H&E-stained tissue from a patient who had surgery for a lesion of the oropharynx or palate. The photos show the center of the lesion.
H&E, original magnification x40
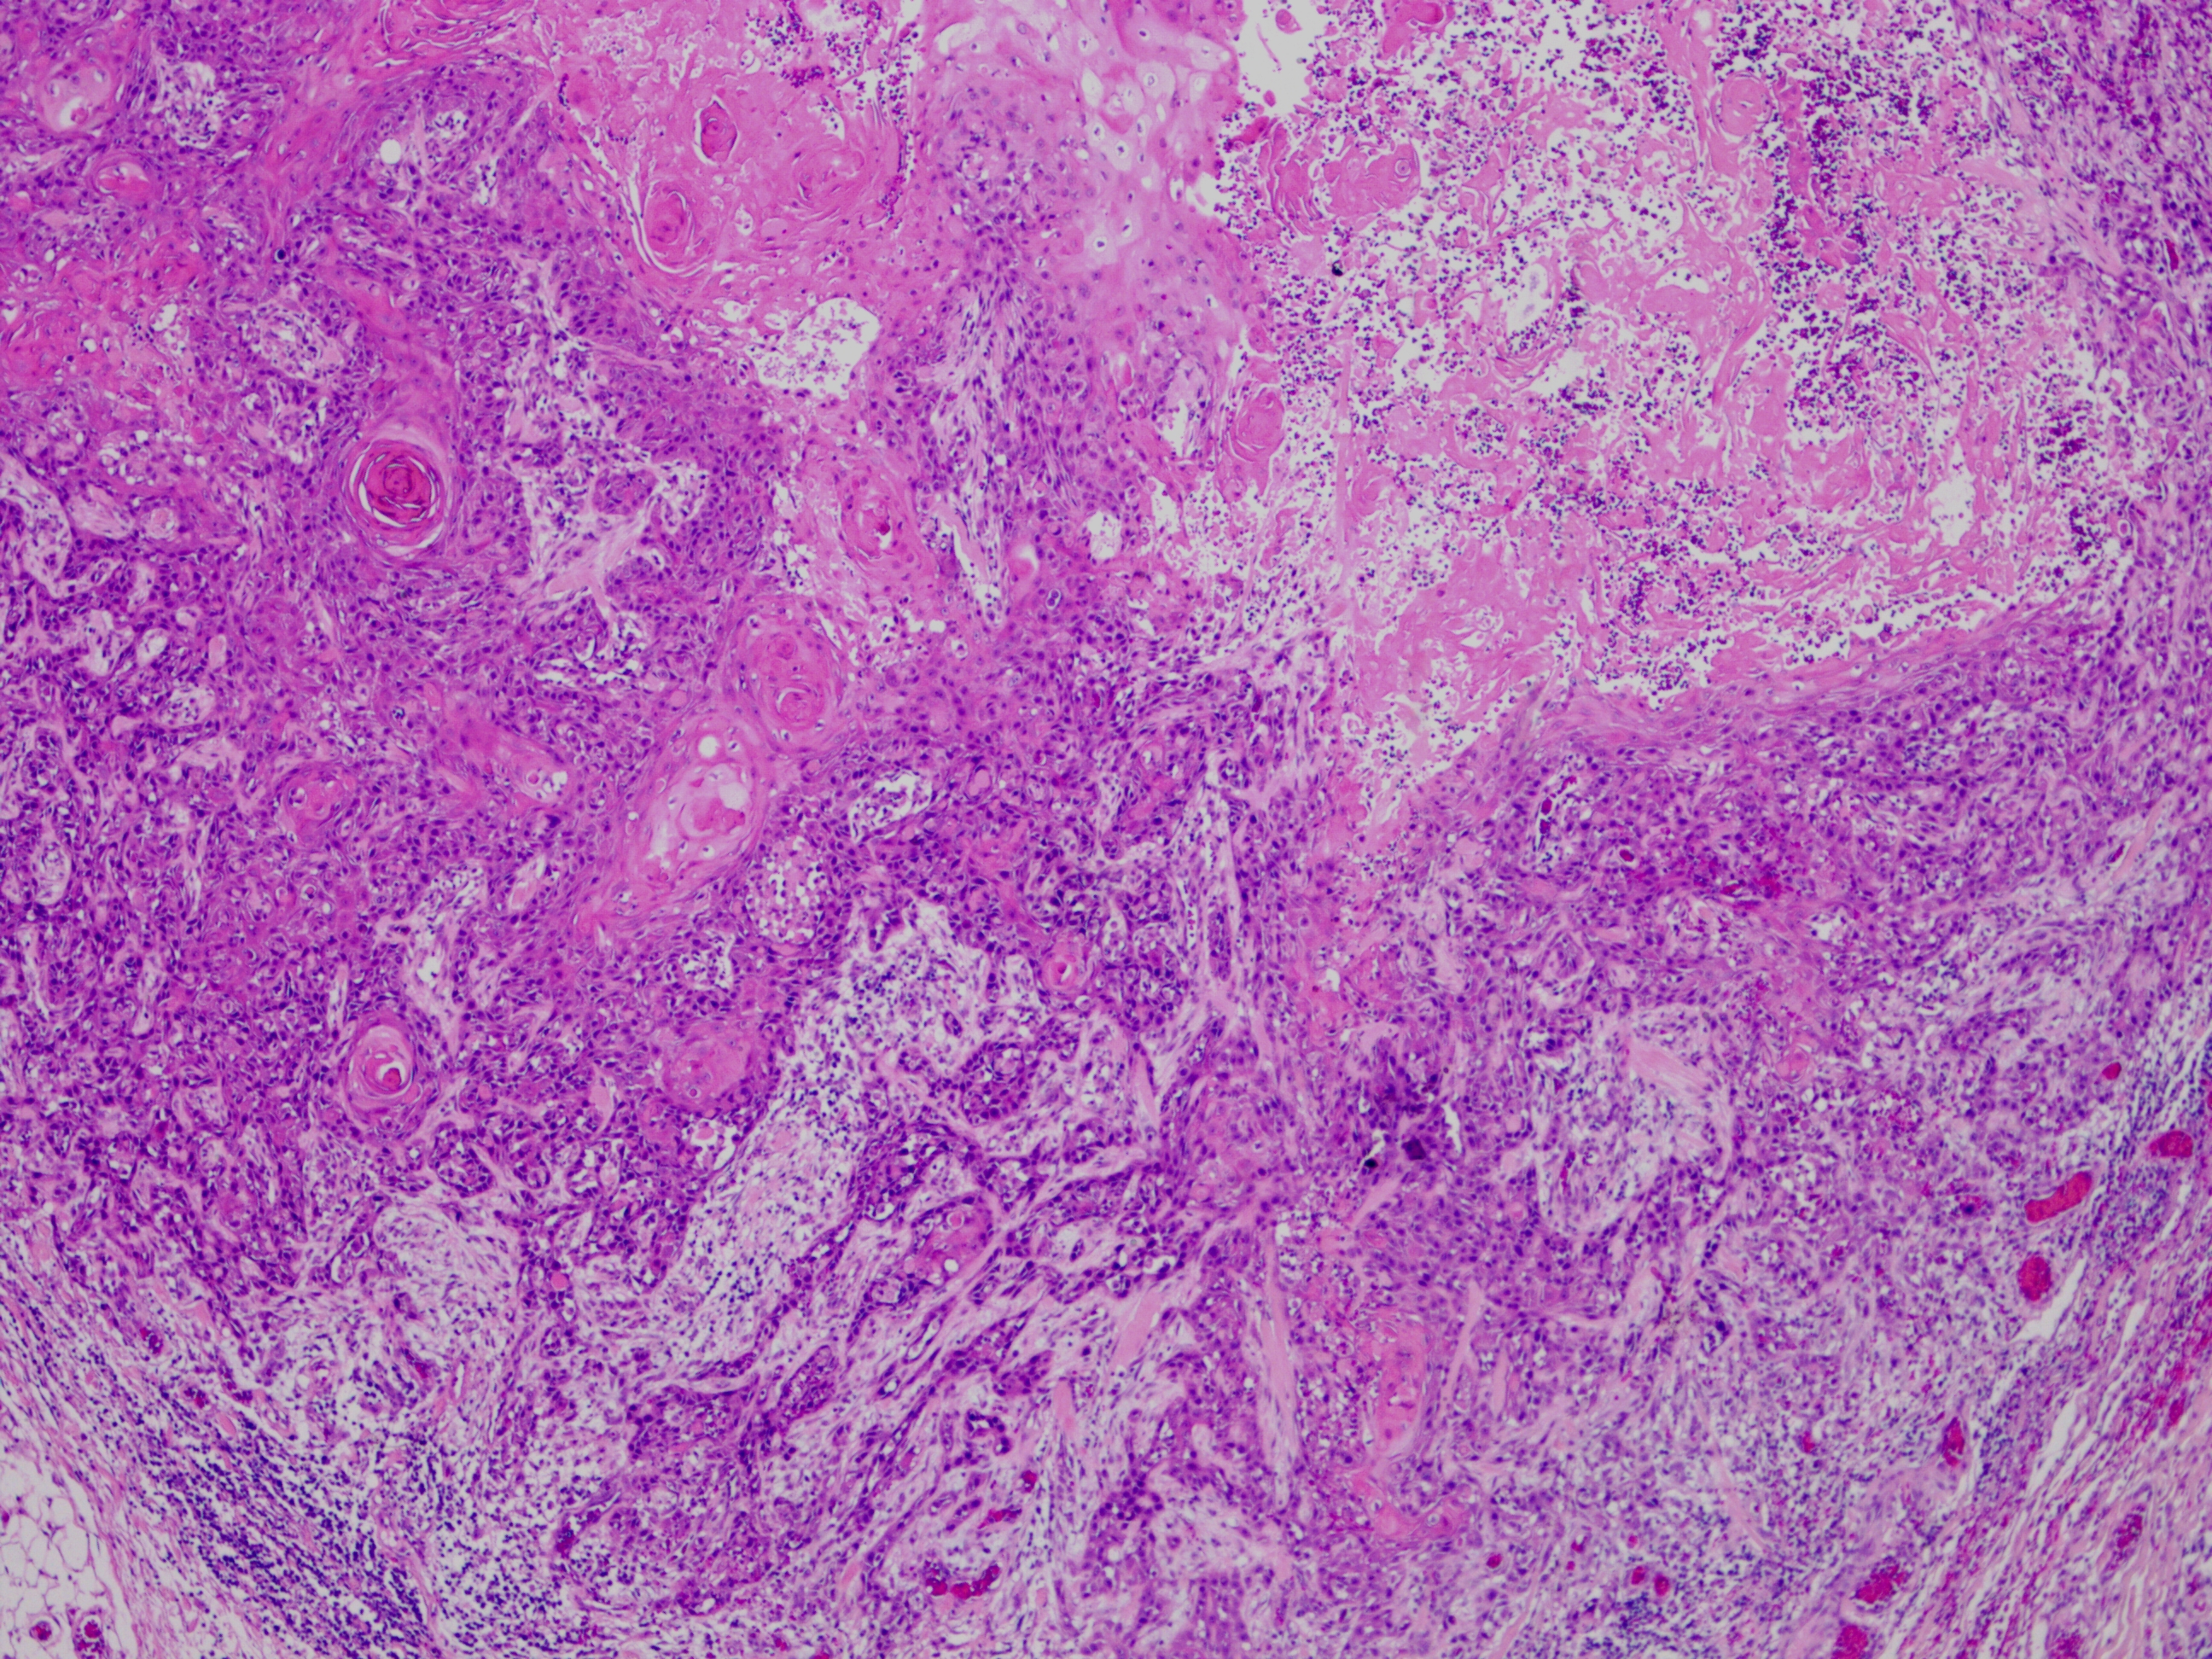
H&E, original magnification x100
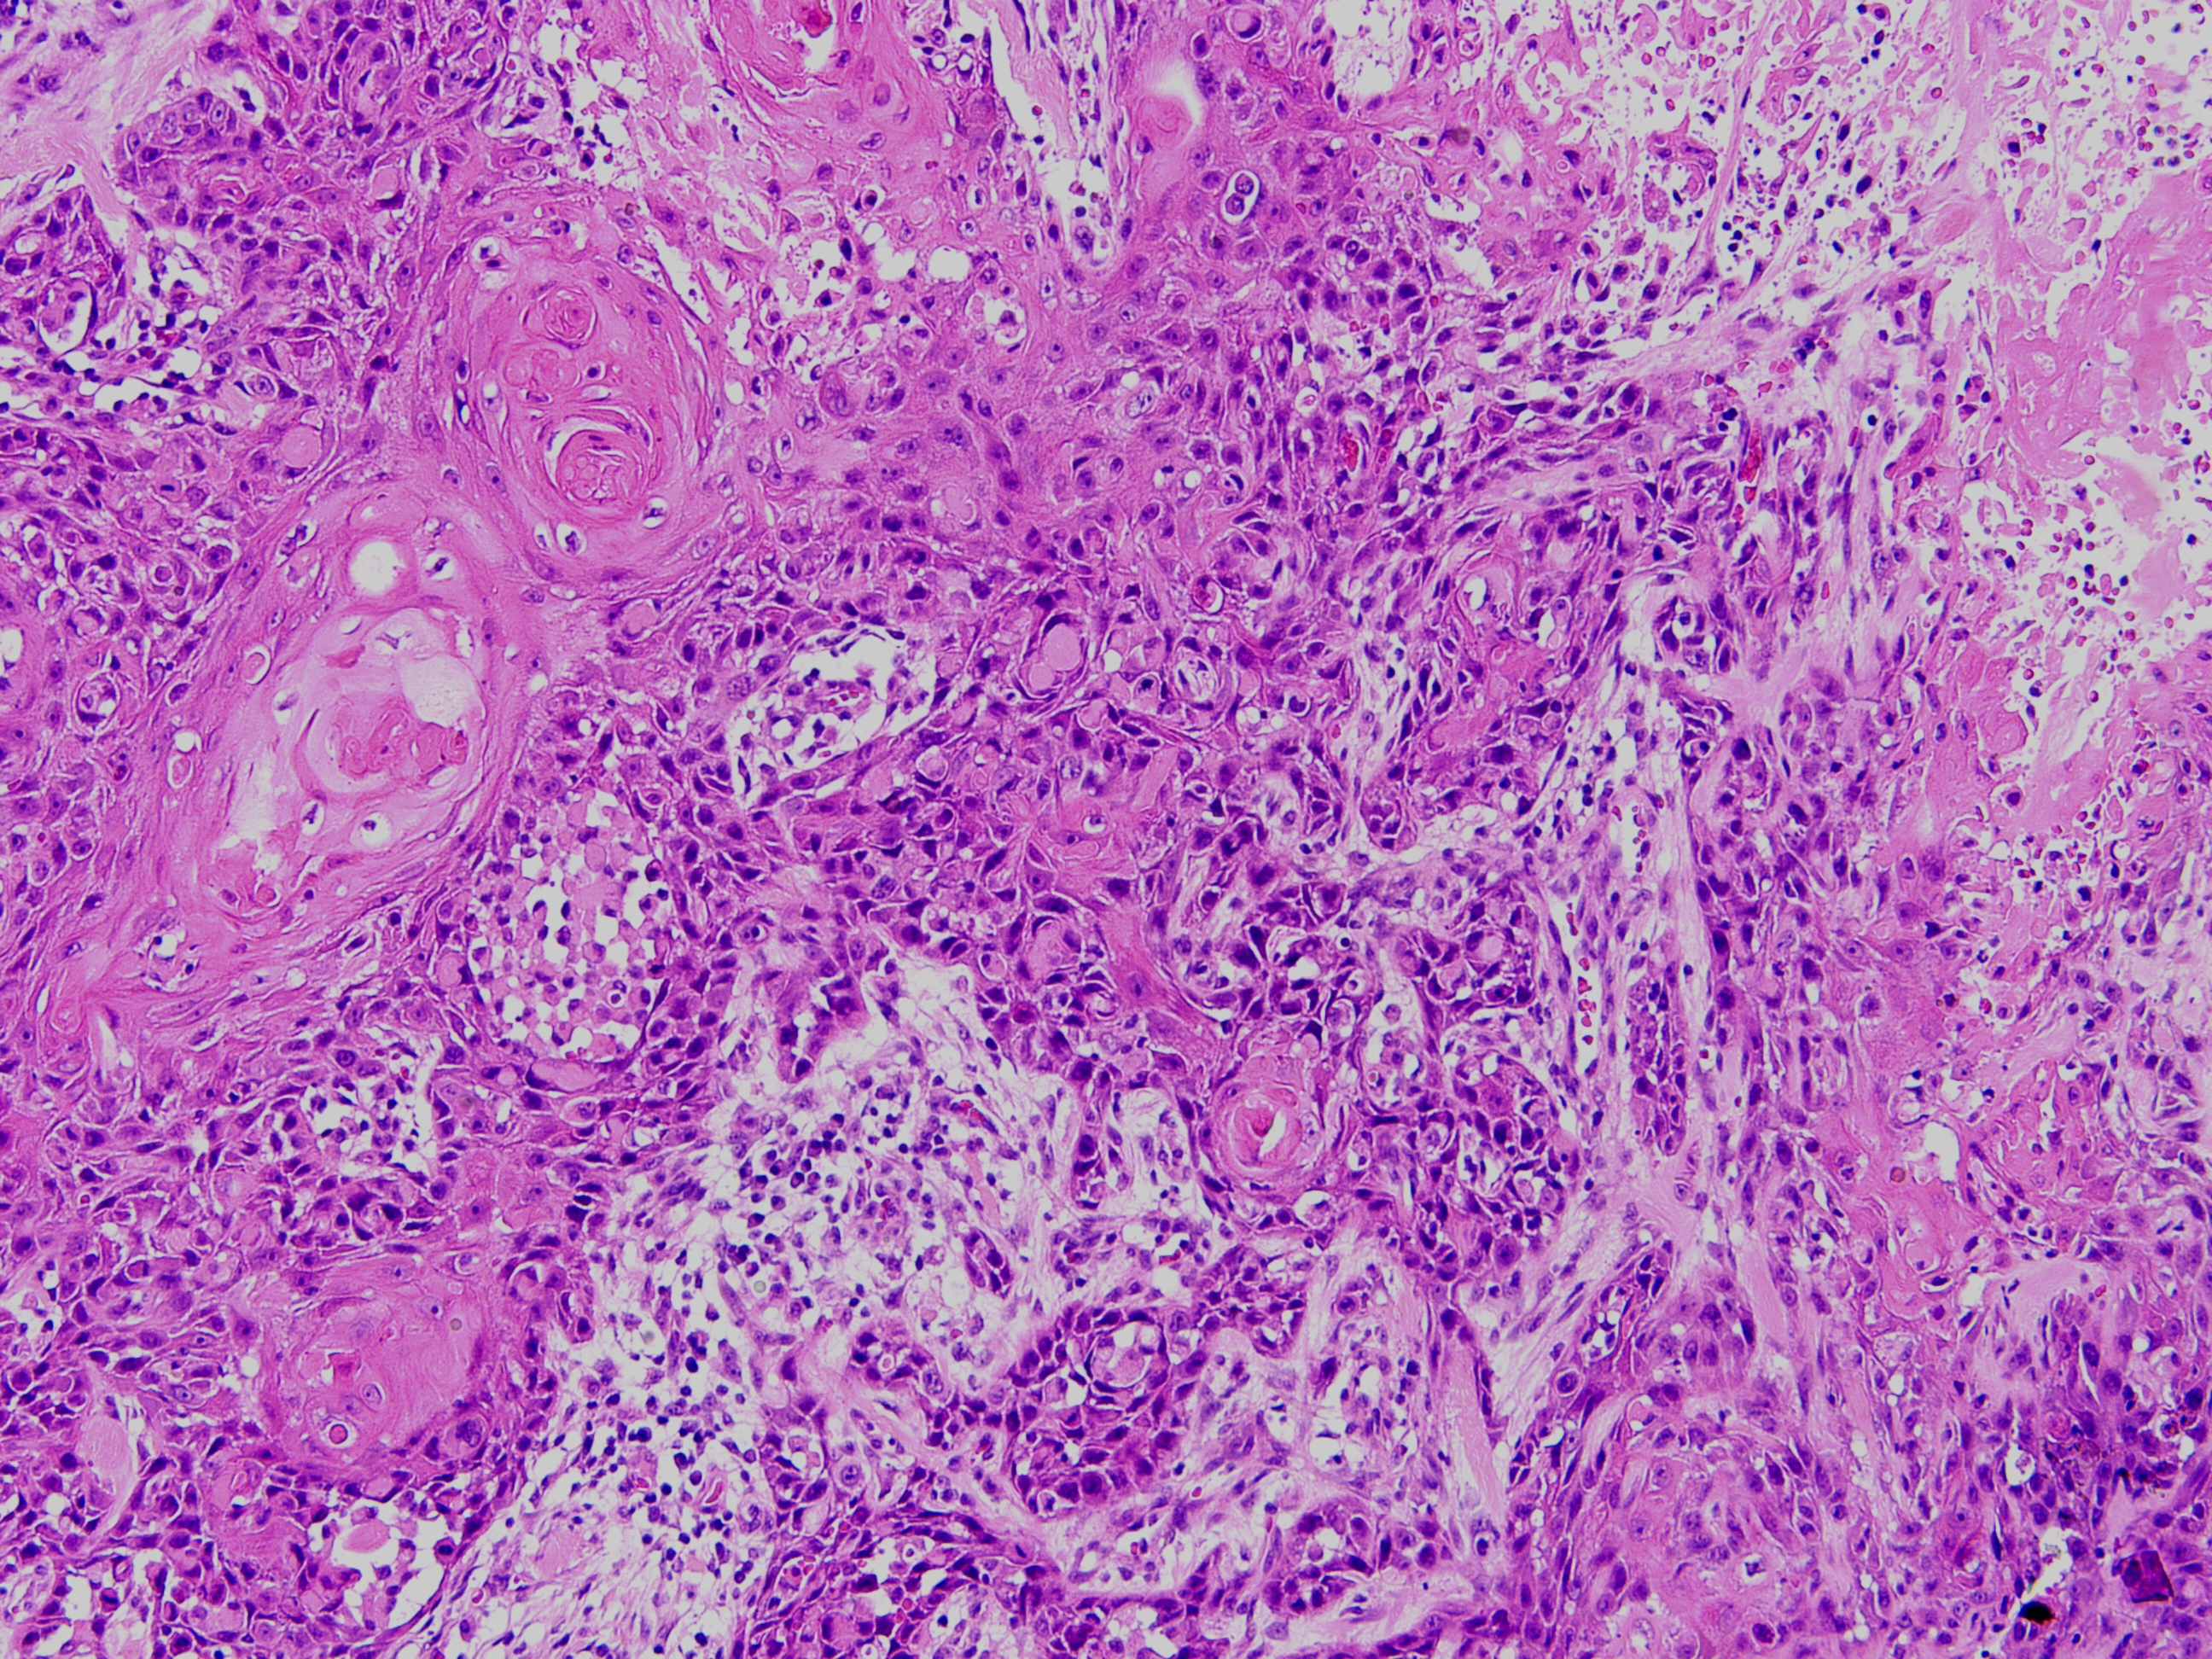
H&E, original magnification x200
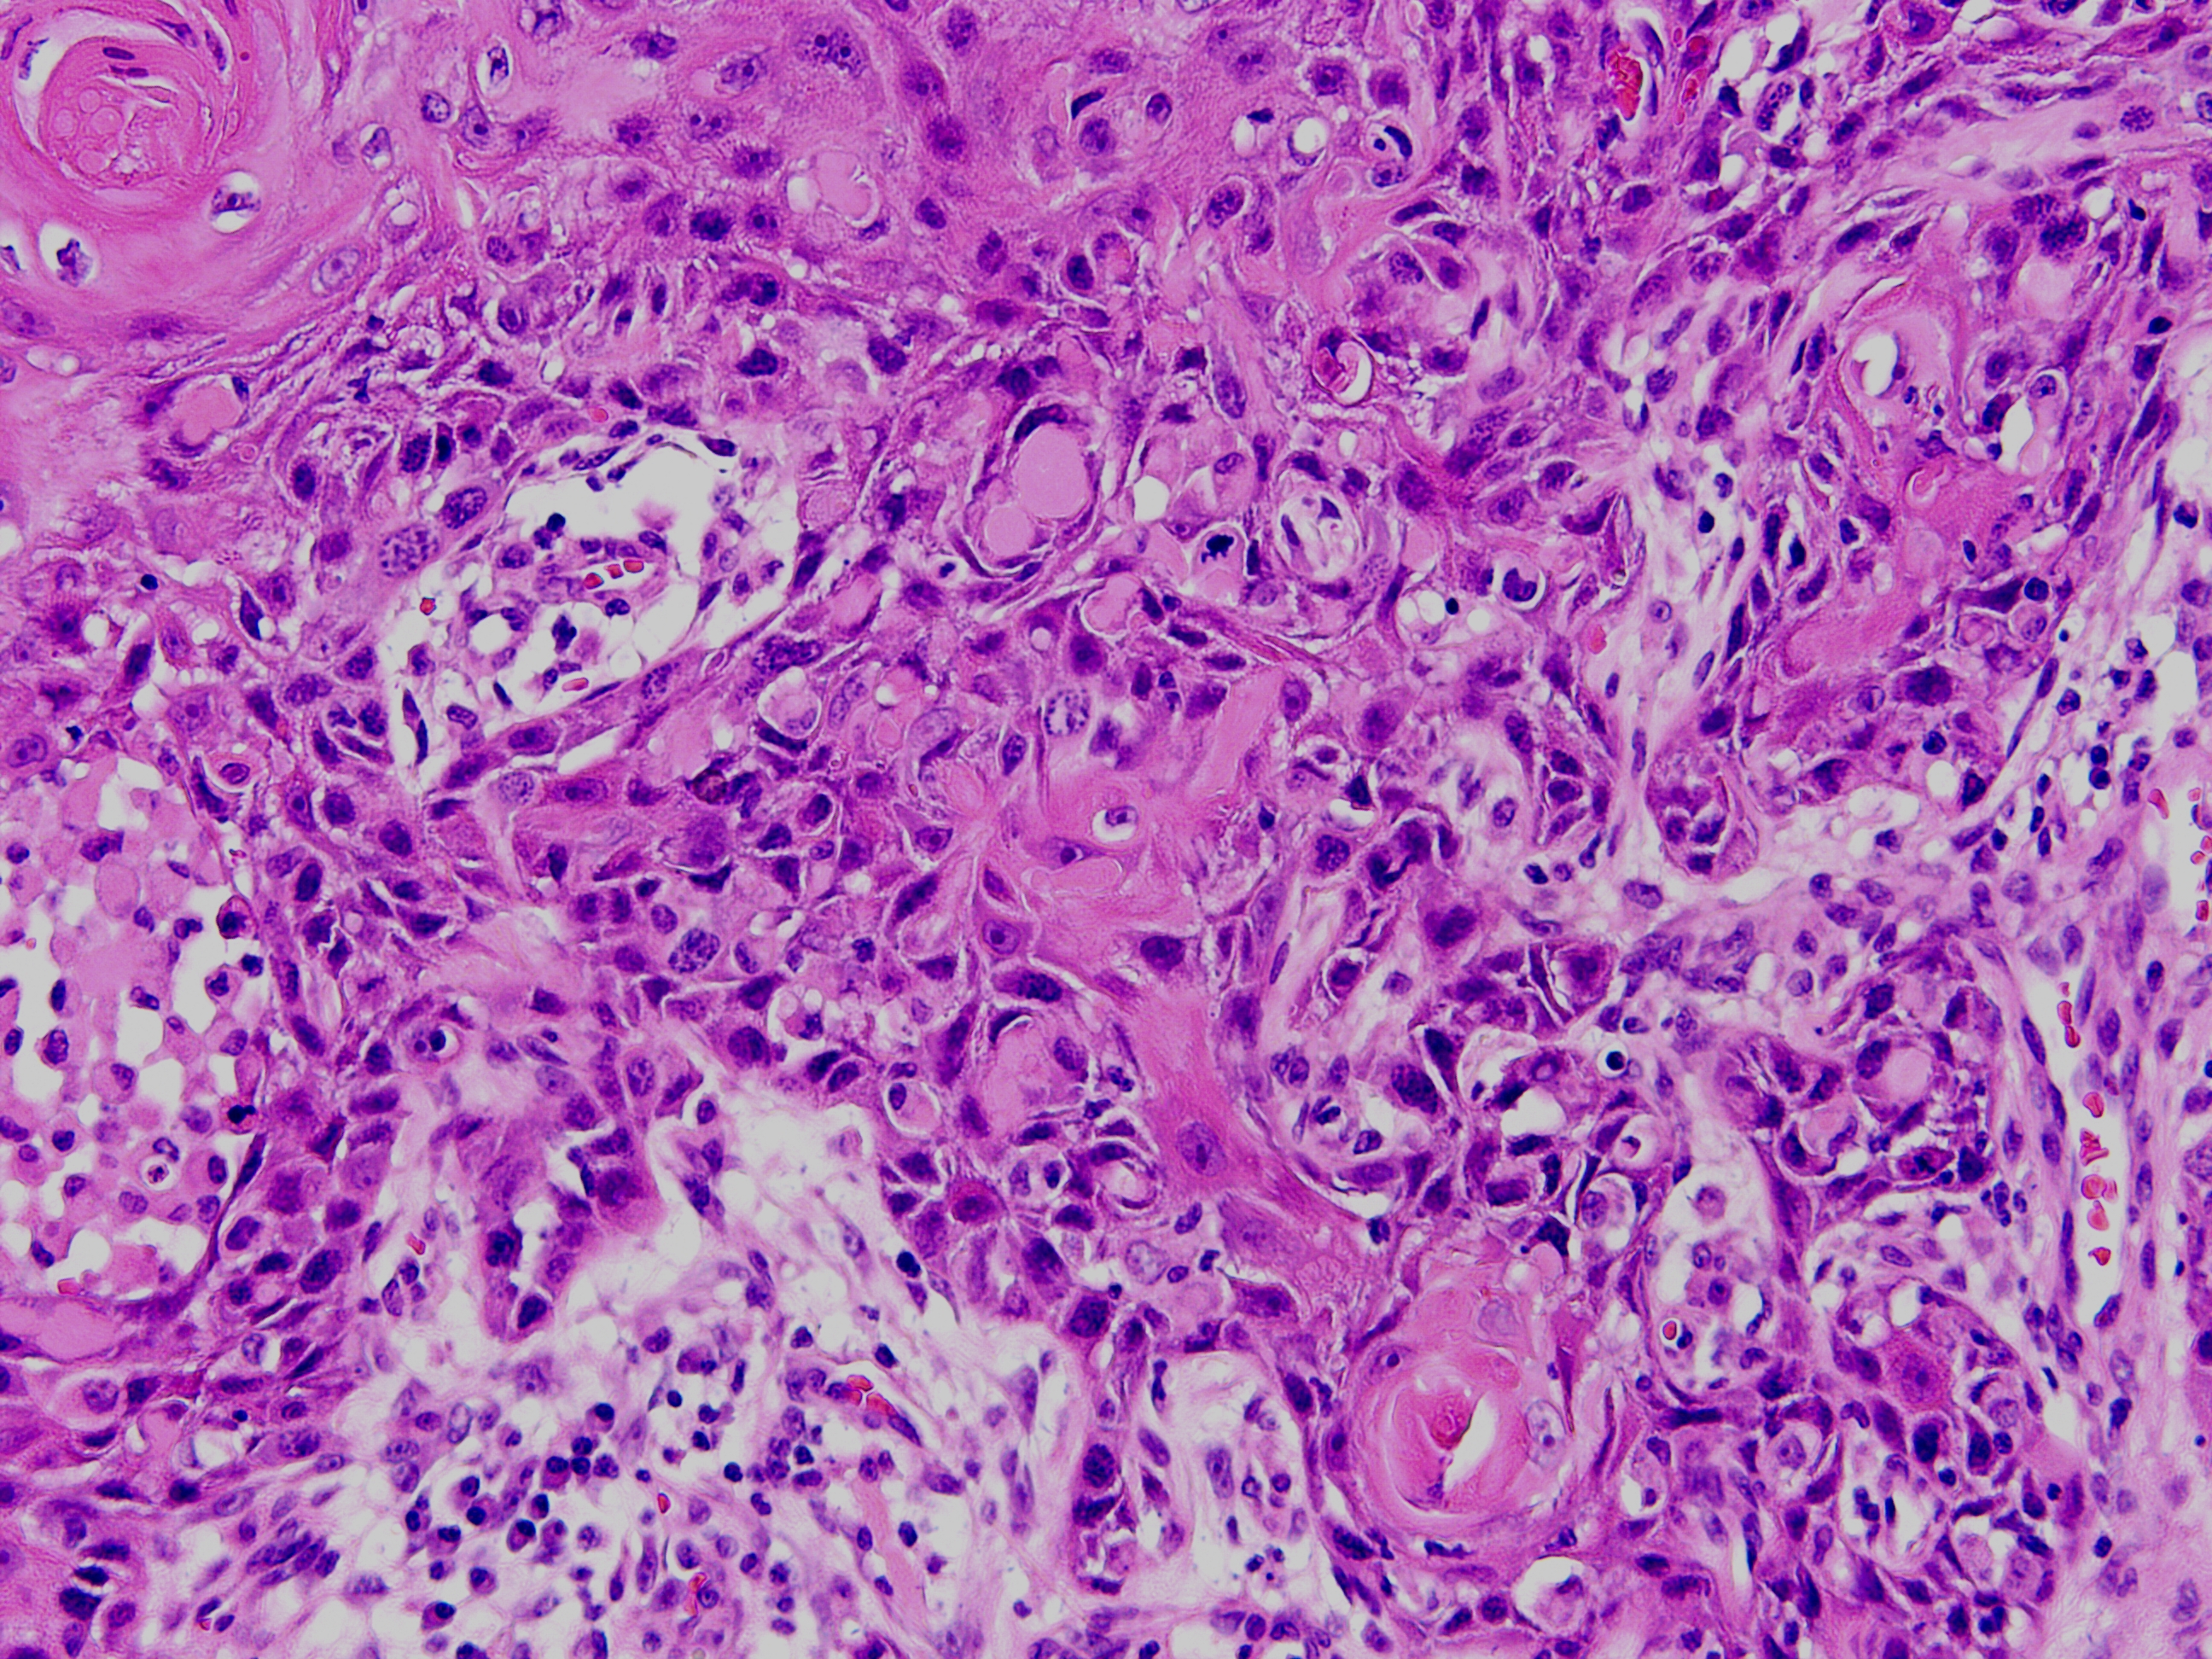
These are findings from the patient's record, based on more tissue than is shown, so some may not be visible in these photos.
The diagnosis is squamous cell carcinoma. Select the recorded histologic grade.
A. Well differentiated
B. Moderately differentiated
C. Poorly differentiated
Answer: C. Poorly differentiated.
The record does not list vascular invasion, perineural invasion or metastasis to head and neck lymph nodes. The resection margin was clear of tumor.